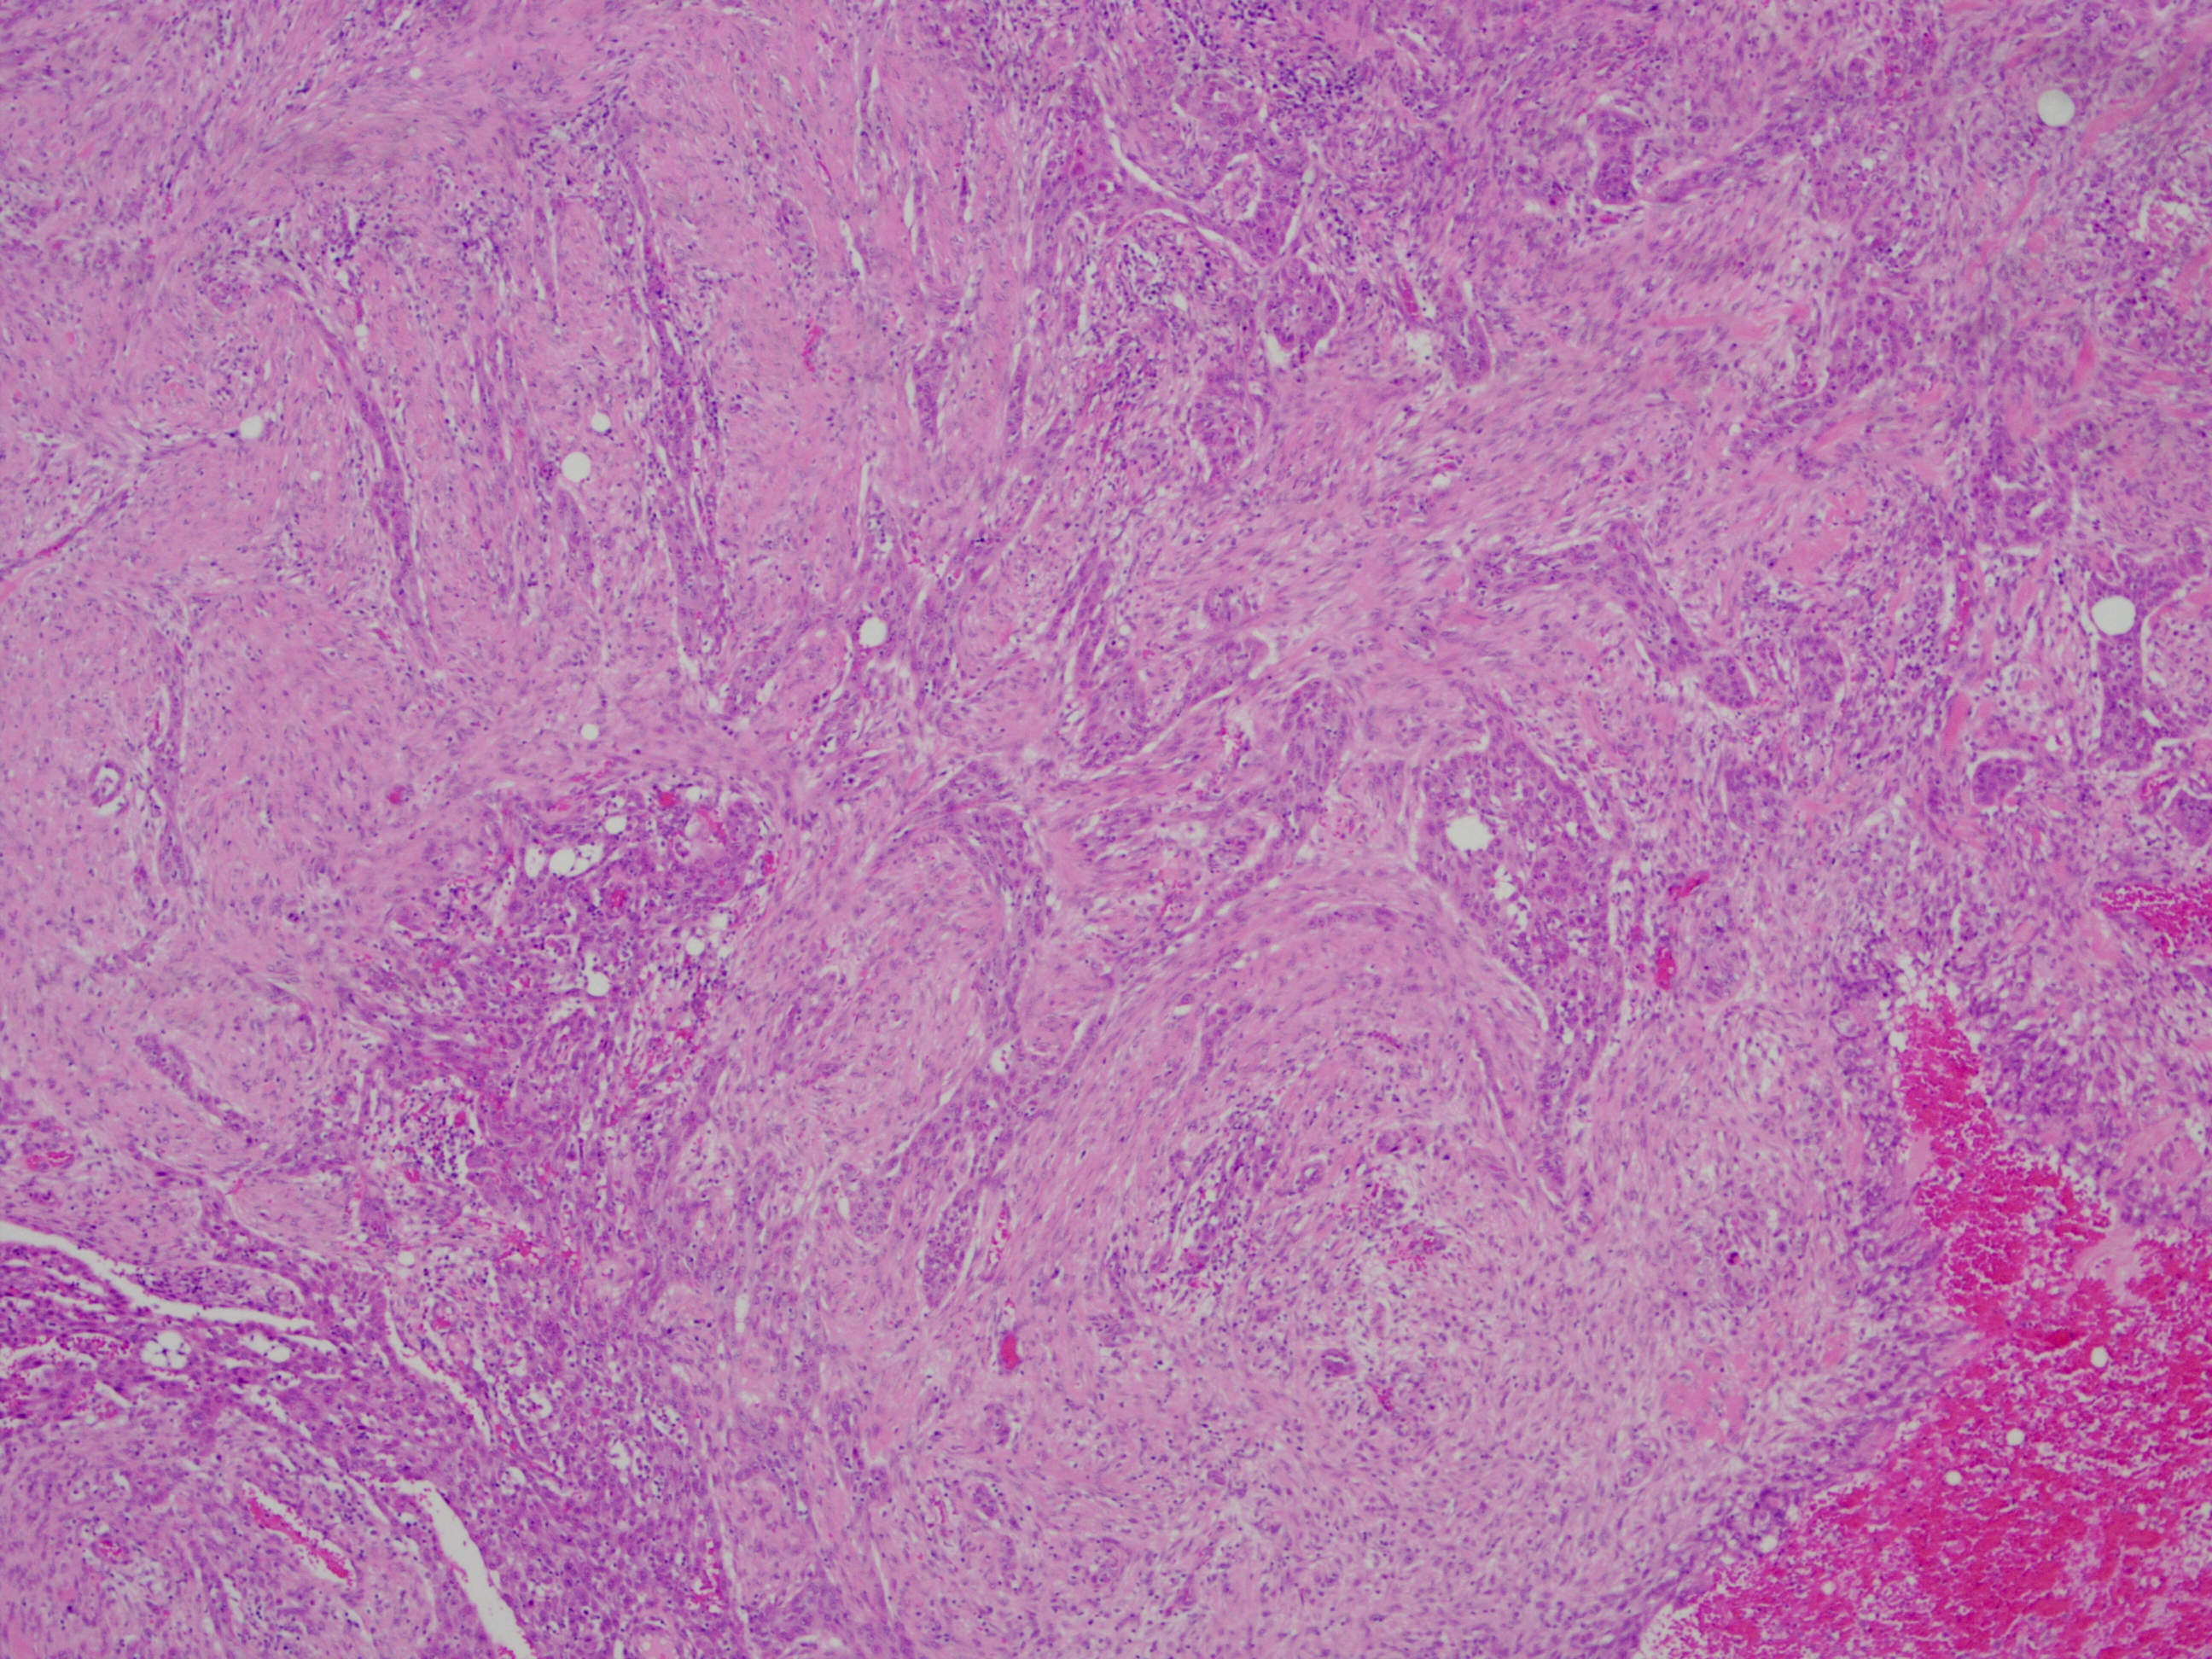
Above: 4× objective.
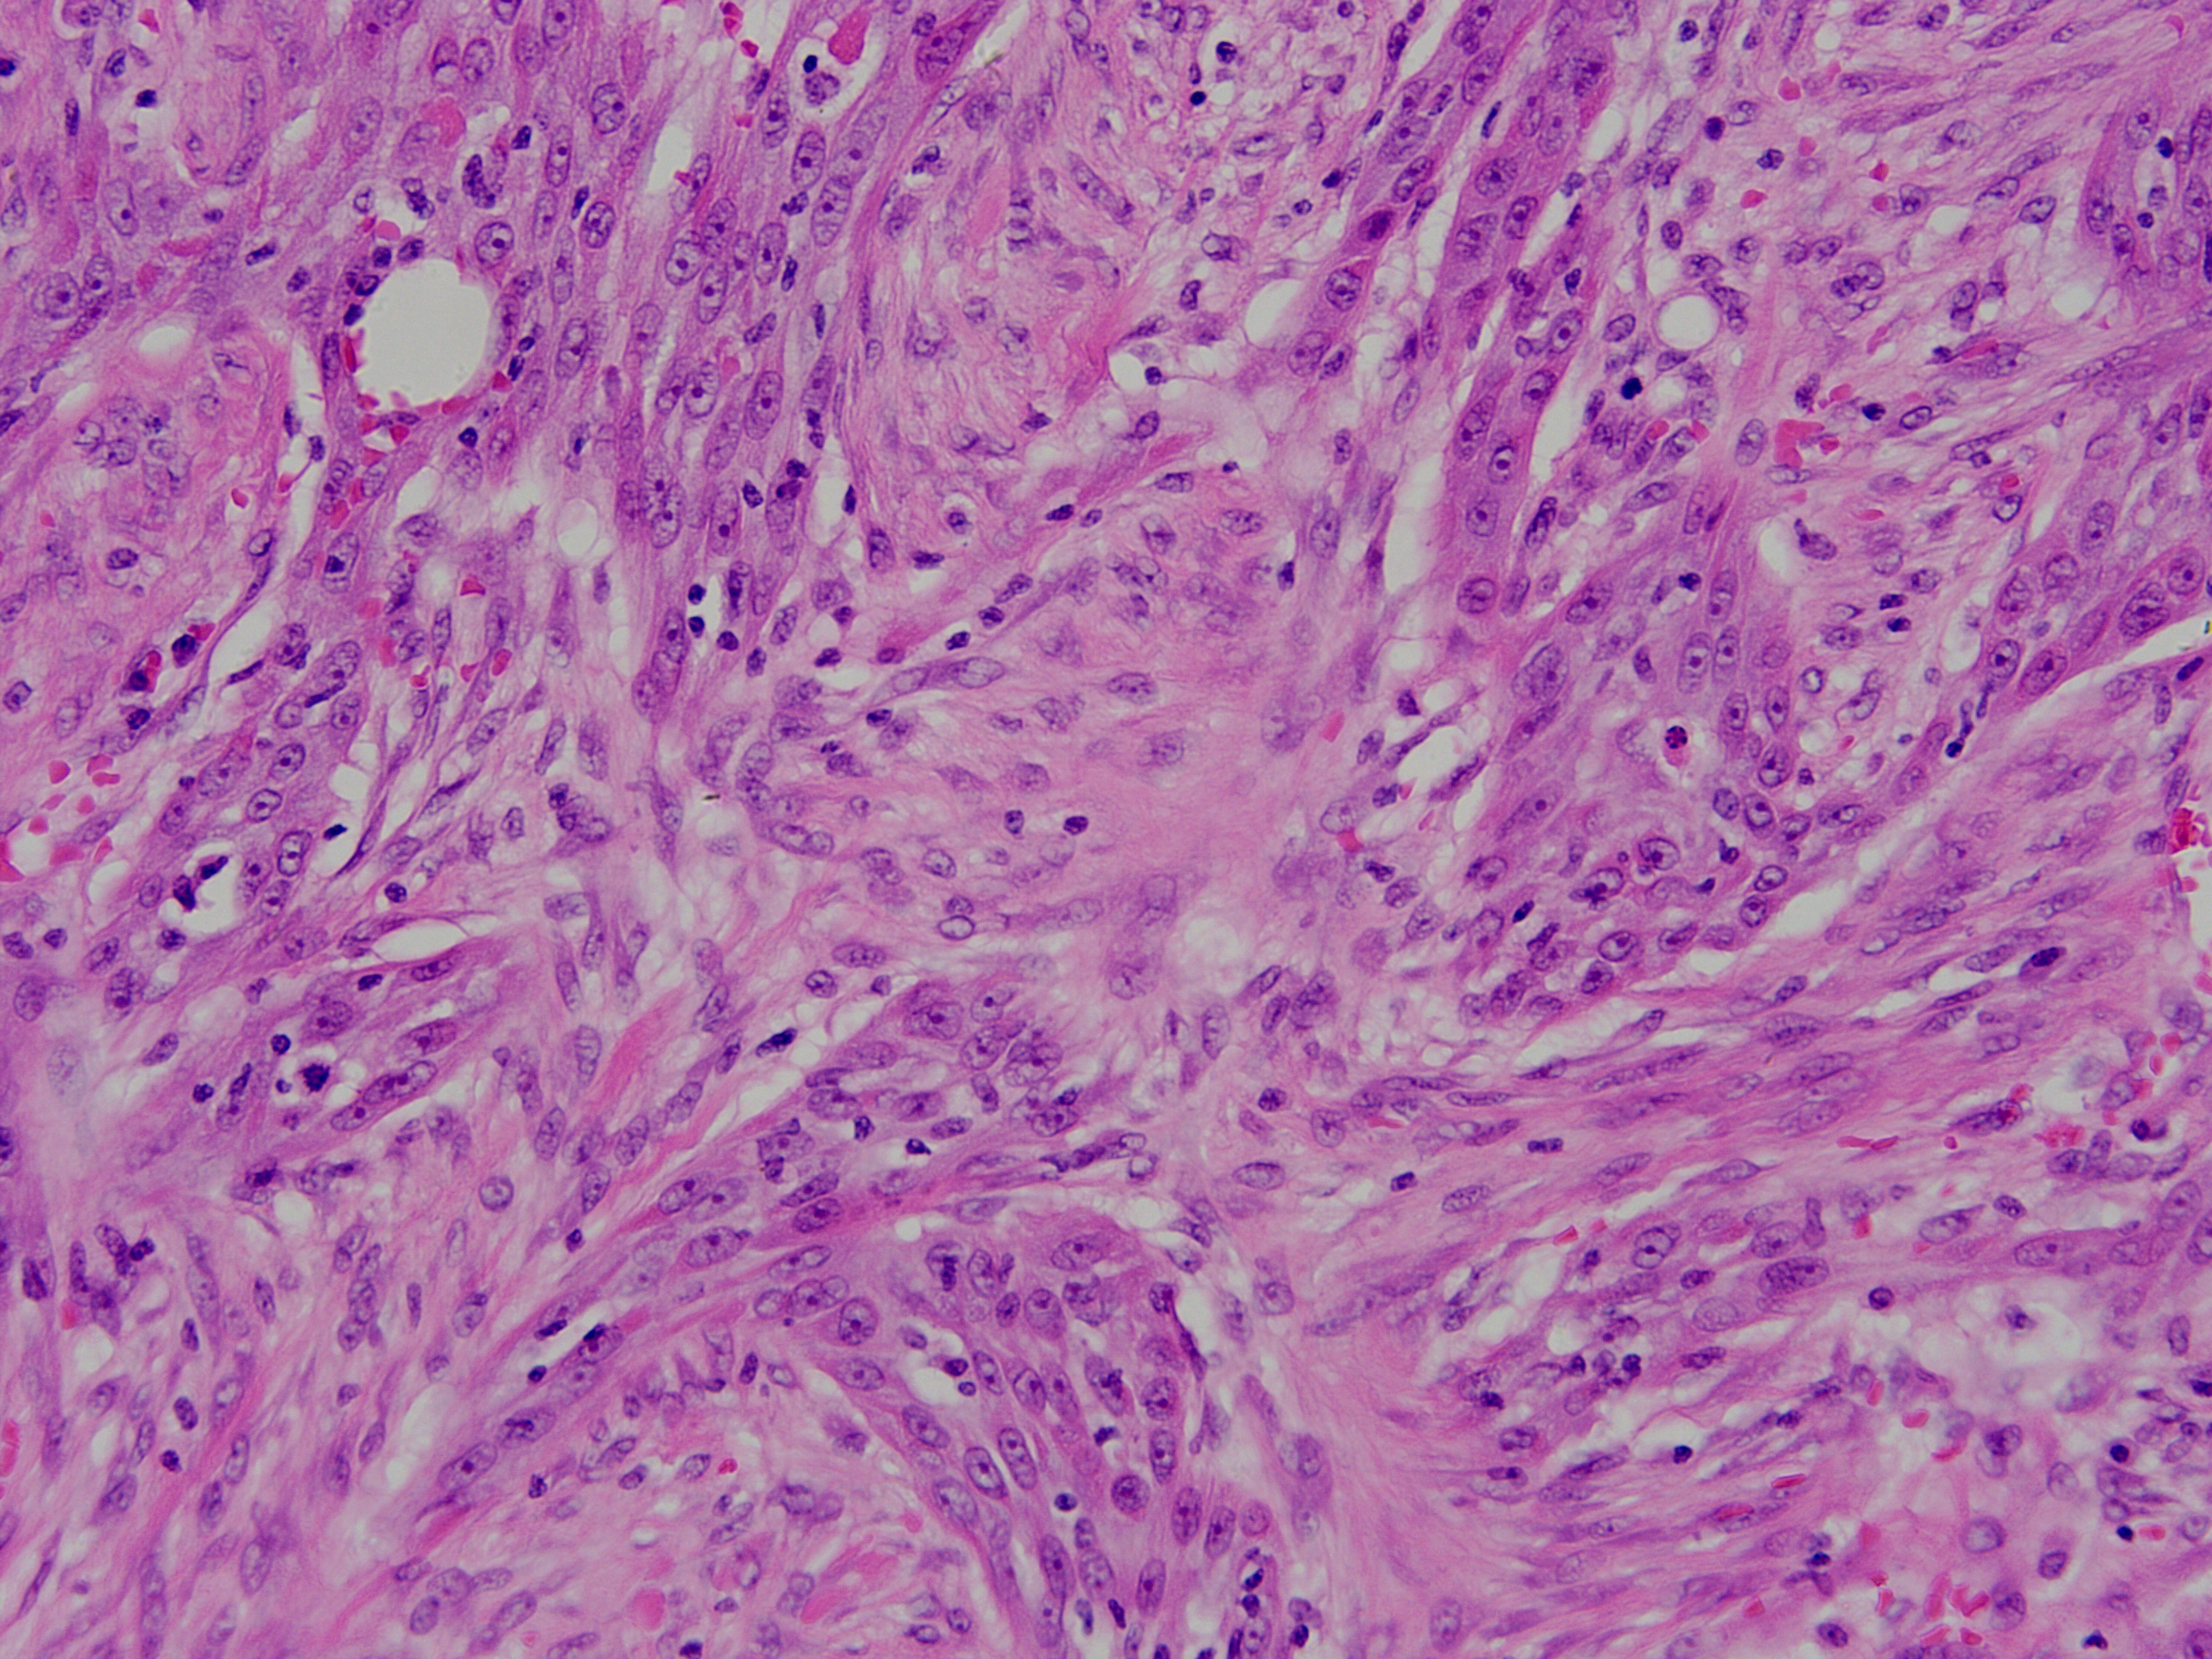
Above: 20× objective.
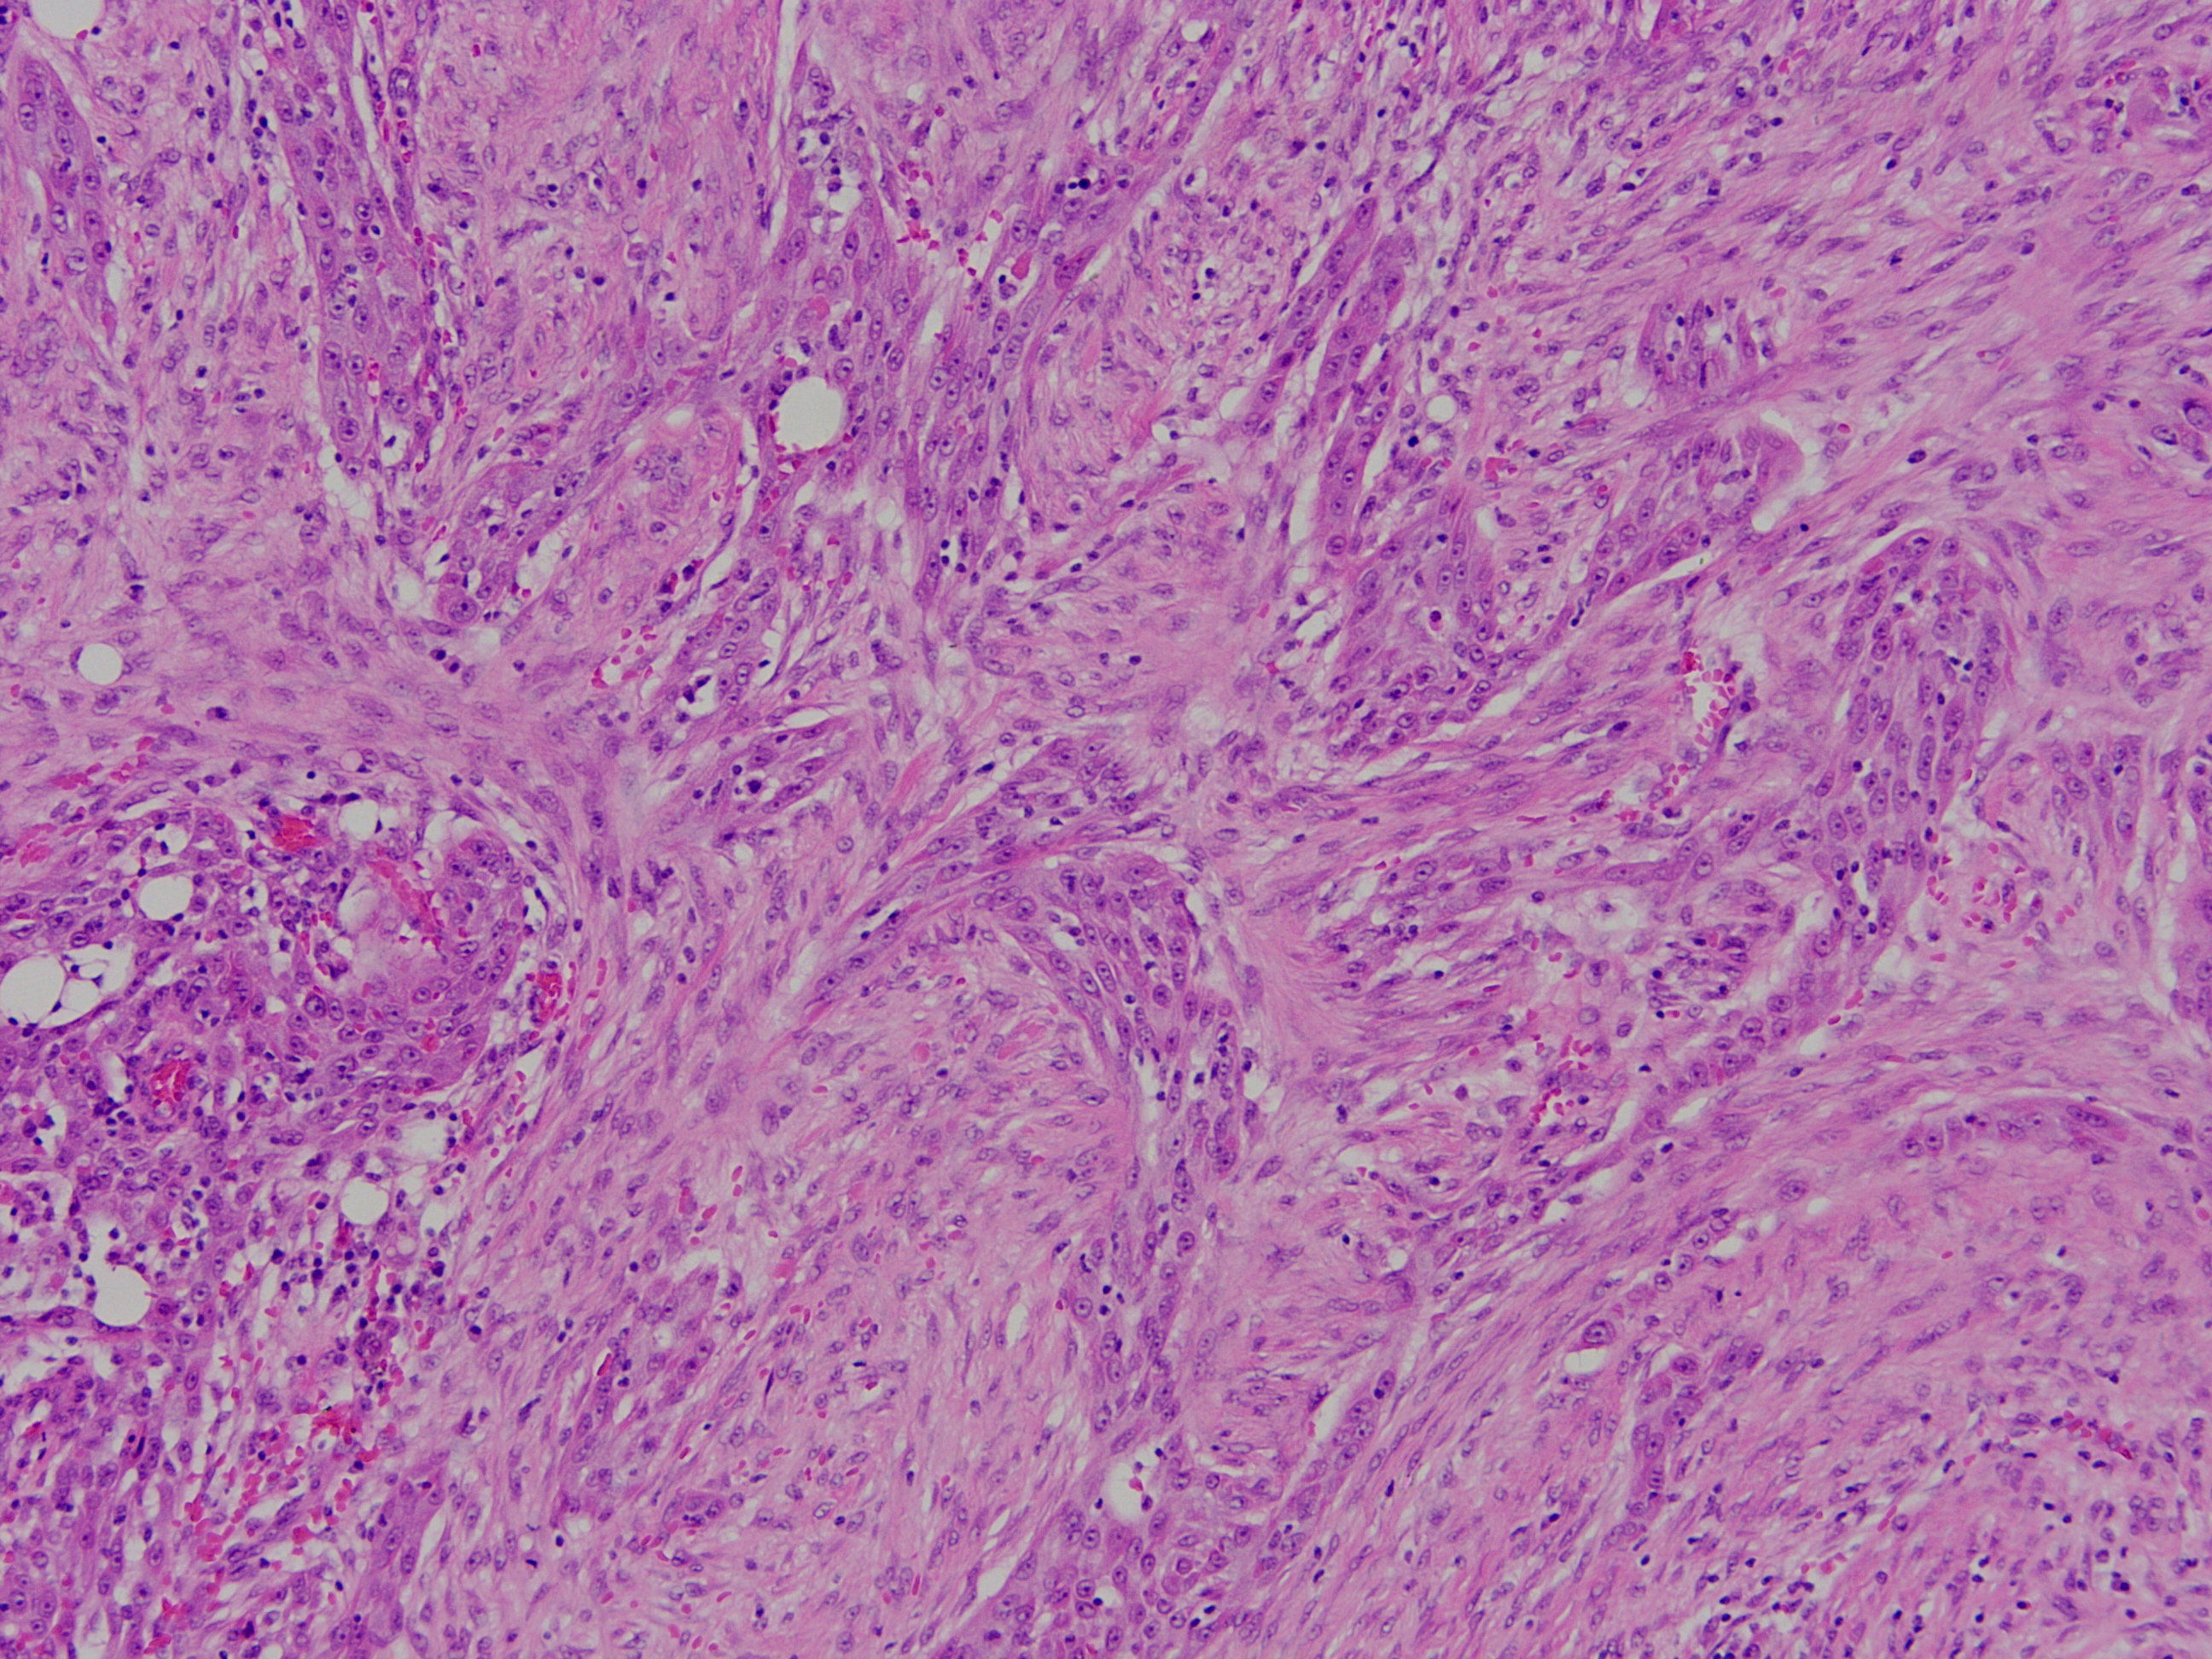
Above: 10× objective.
Three views of one area: a lesion removed from the mouth or throat, stained with H&E, showing the tumor.
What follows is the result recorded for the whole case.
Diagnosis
Moderately differentiated squamous cell carcinoma of the mouth or throat.